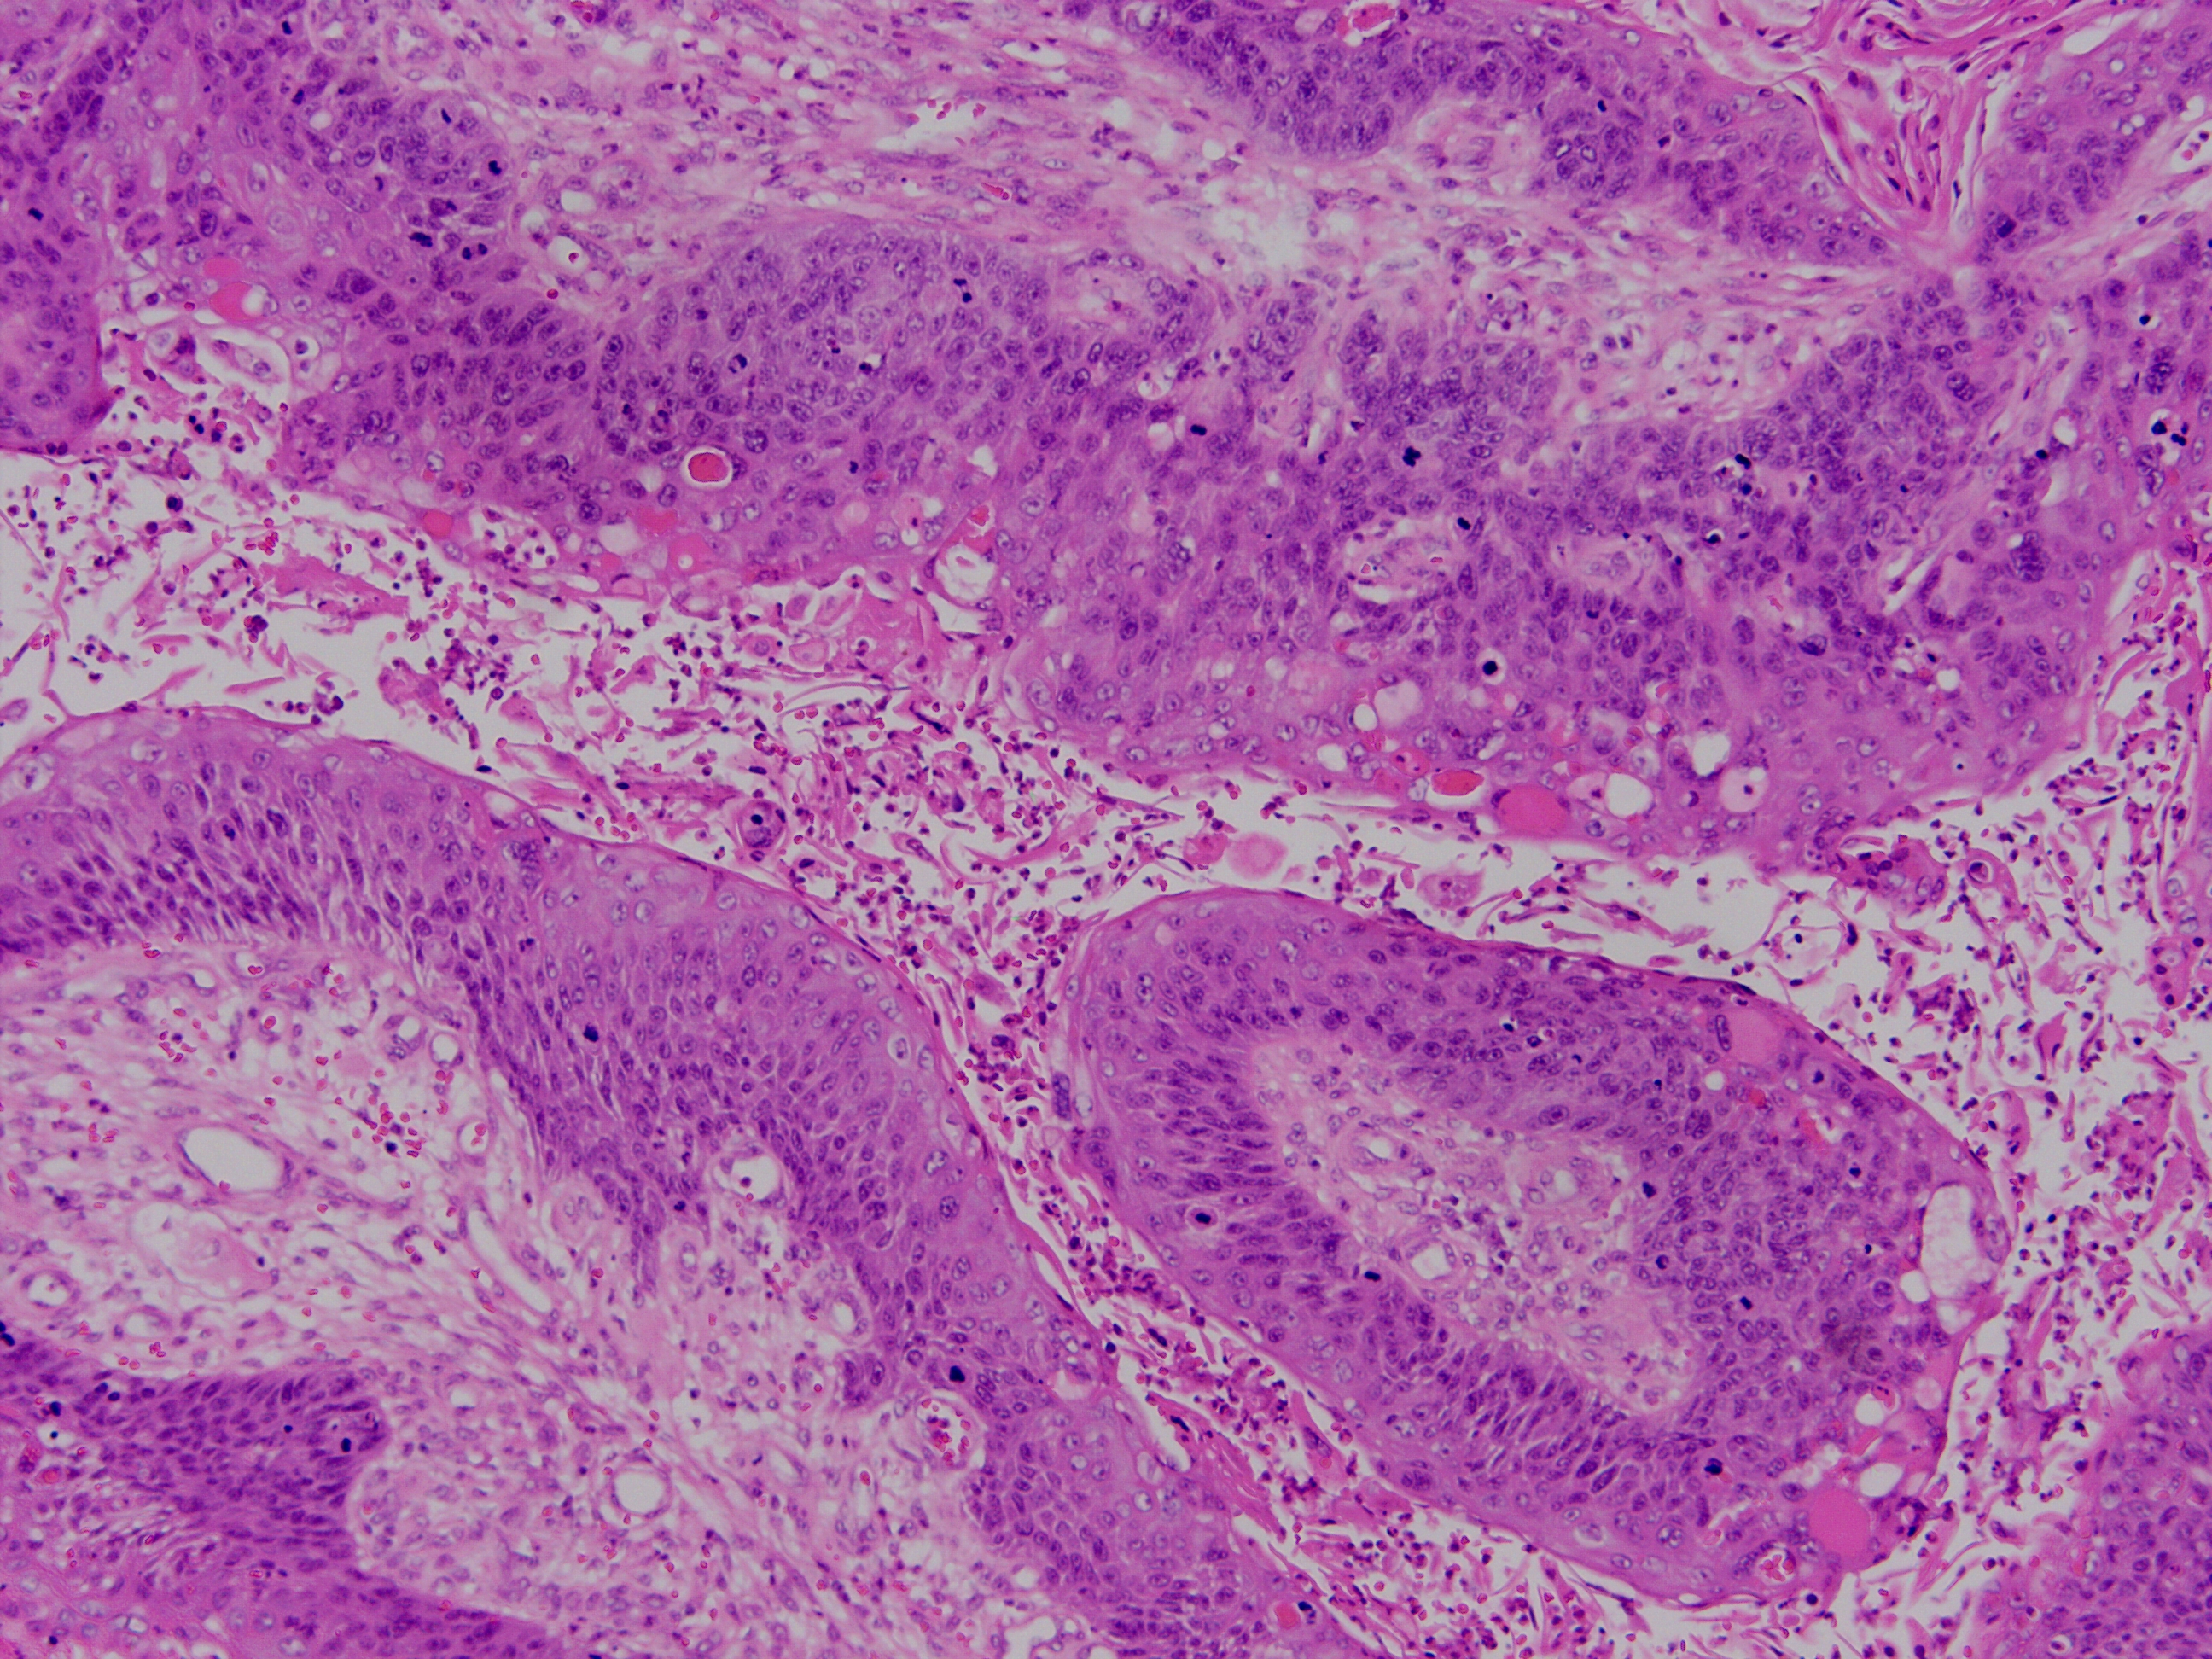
Image 1: H&E stain, 10× objective.
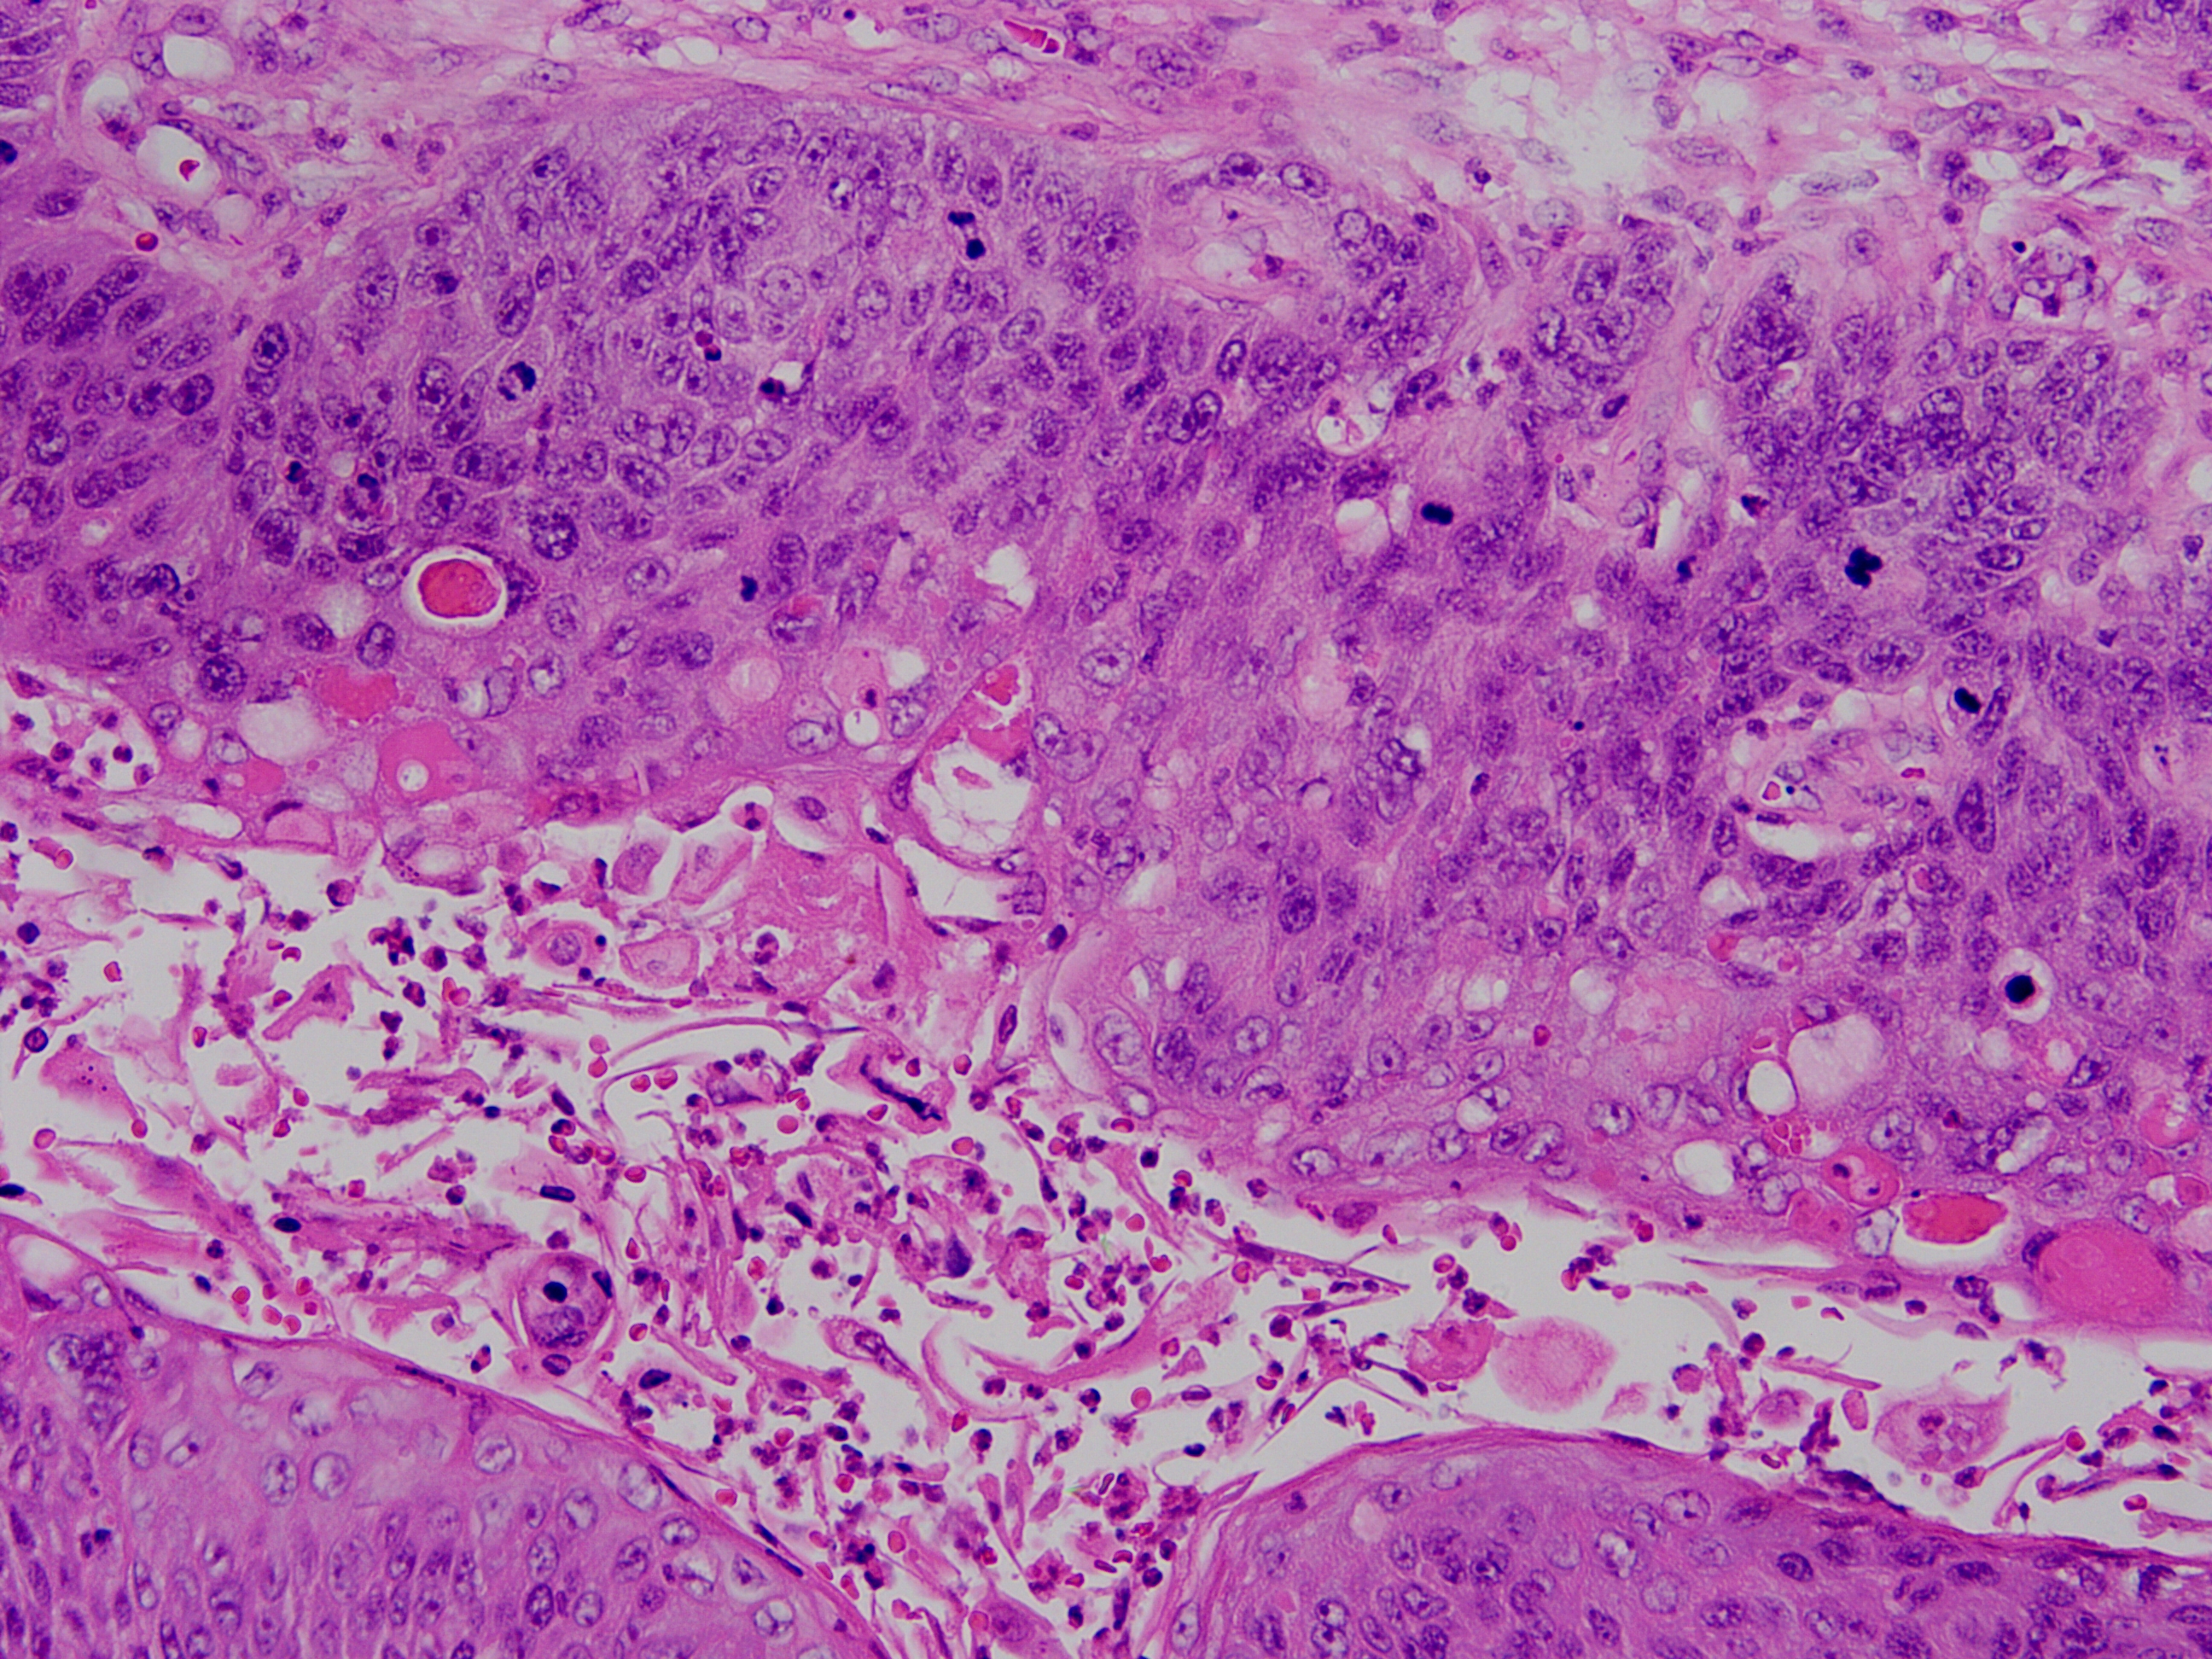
Image 2: H&E stain, 20× objective.
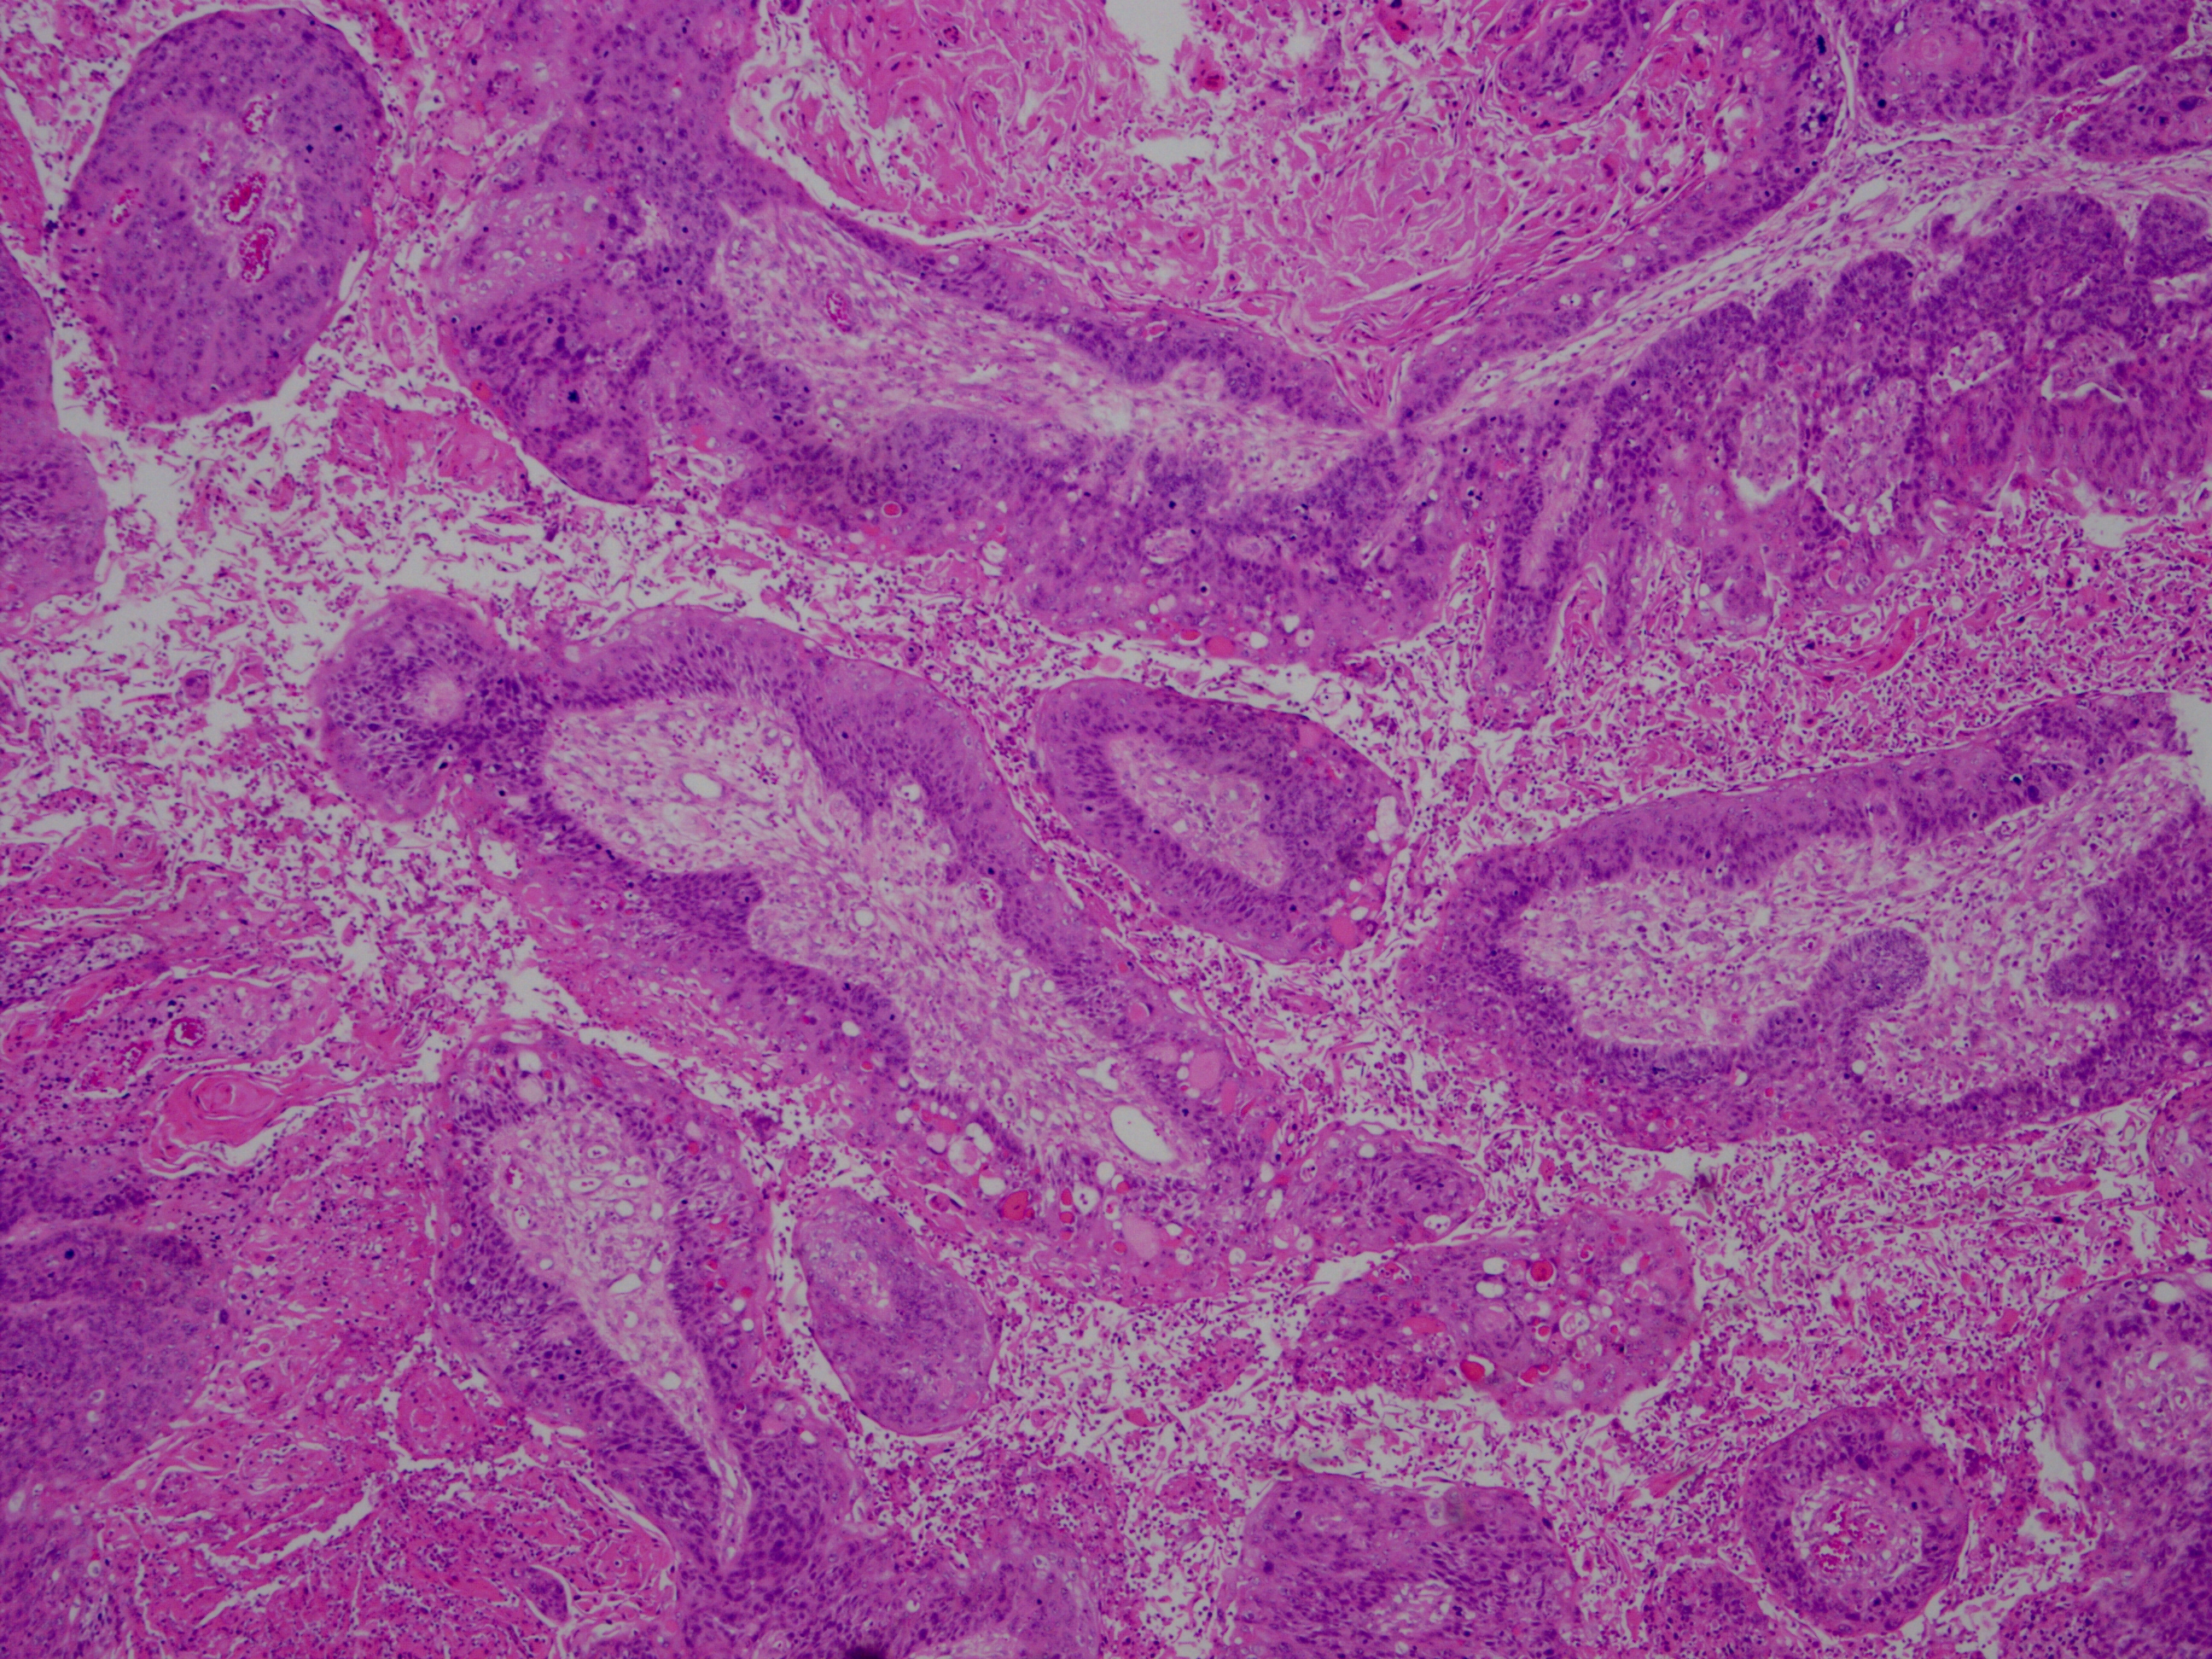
Image 3: H&E stain, 4× objective.
Light microscopy, hematoxylin and eosin stain, tissue from the gingiva or jaw. In view is the tumor core.
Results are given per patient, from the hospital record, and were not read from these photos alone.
{
  "diagnosis": "squamous cell carcinoma",
  "differentiation": "moderately differentiated",
  "recorded_in_chart": {
    "vascular_invasion": false,
    "perineural_invasion": false,
    "lymph_node_metastasis": false,
    "surgical_margin": "negative"
  }
}